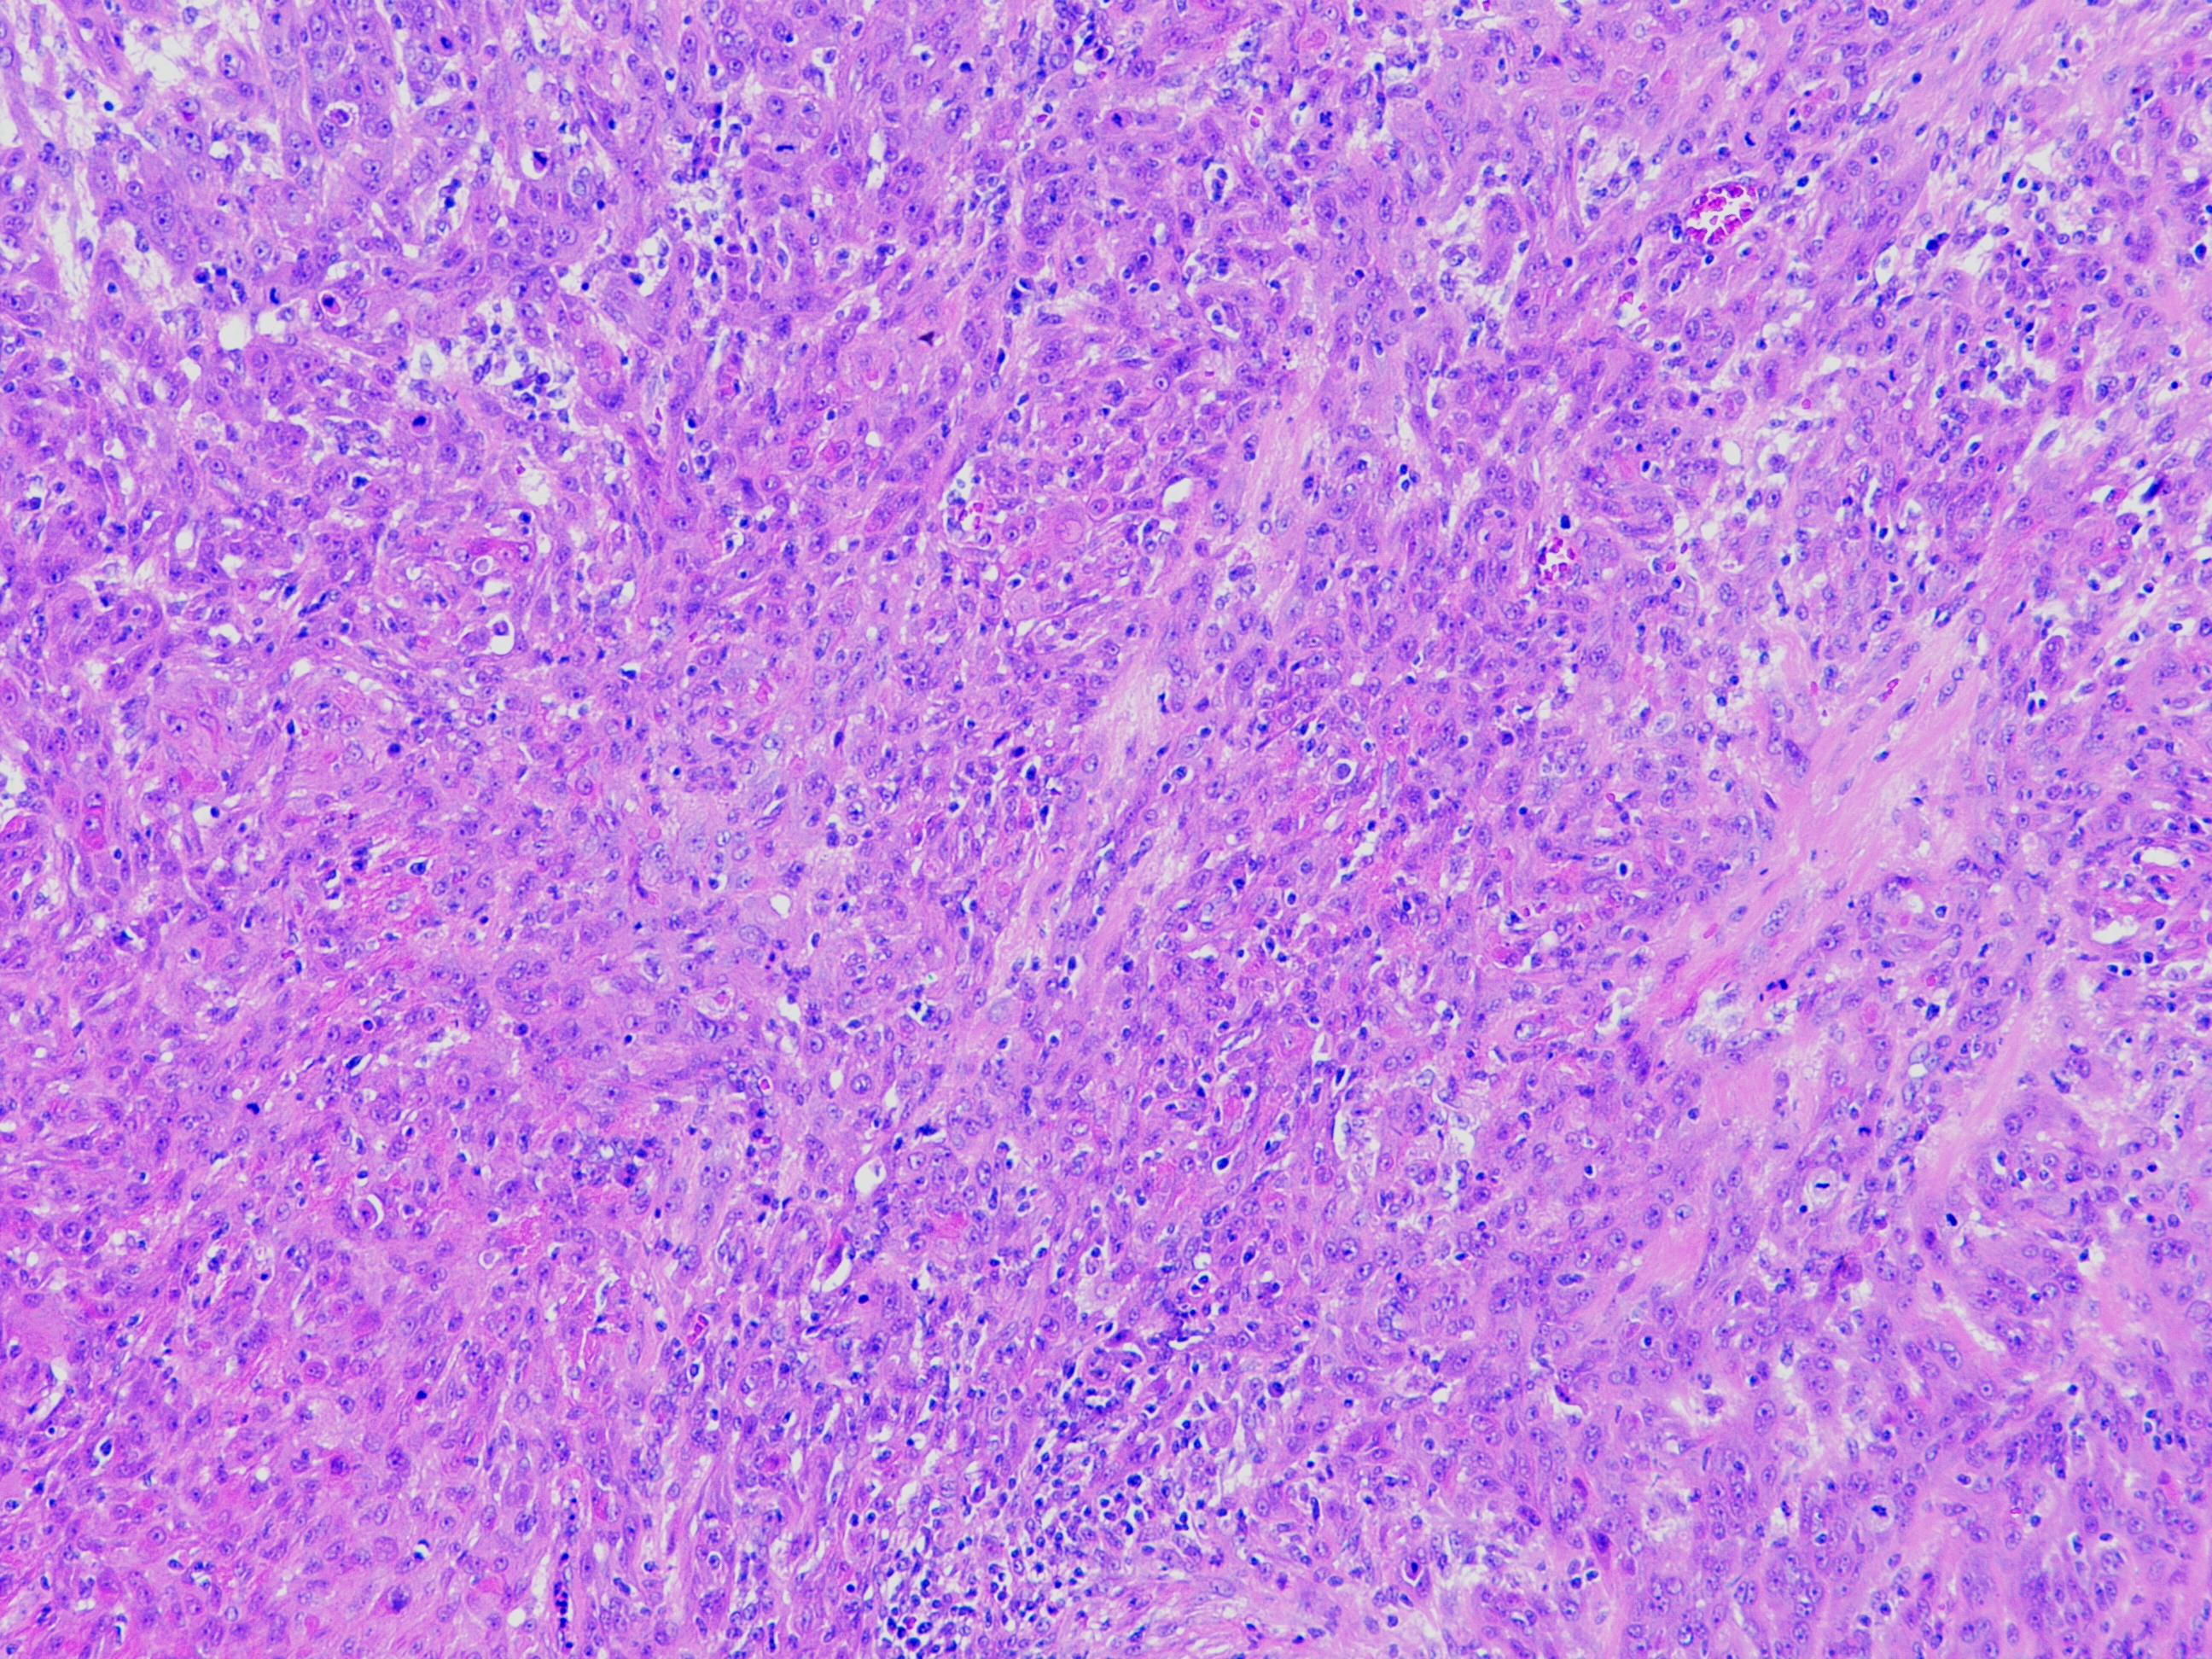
(H&E, original magnification ×100)
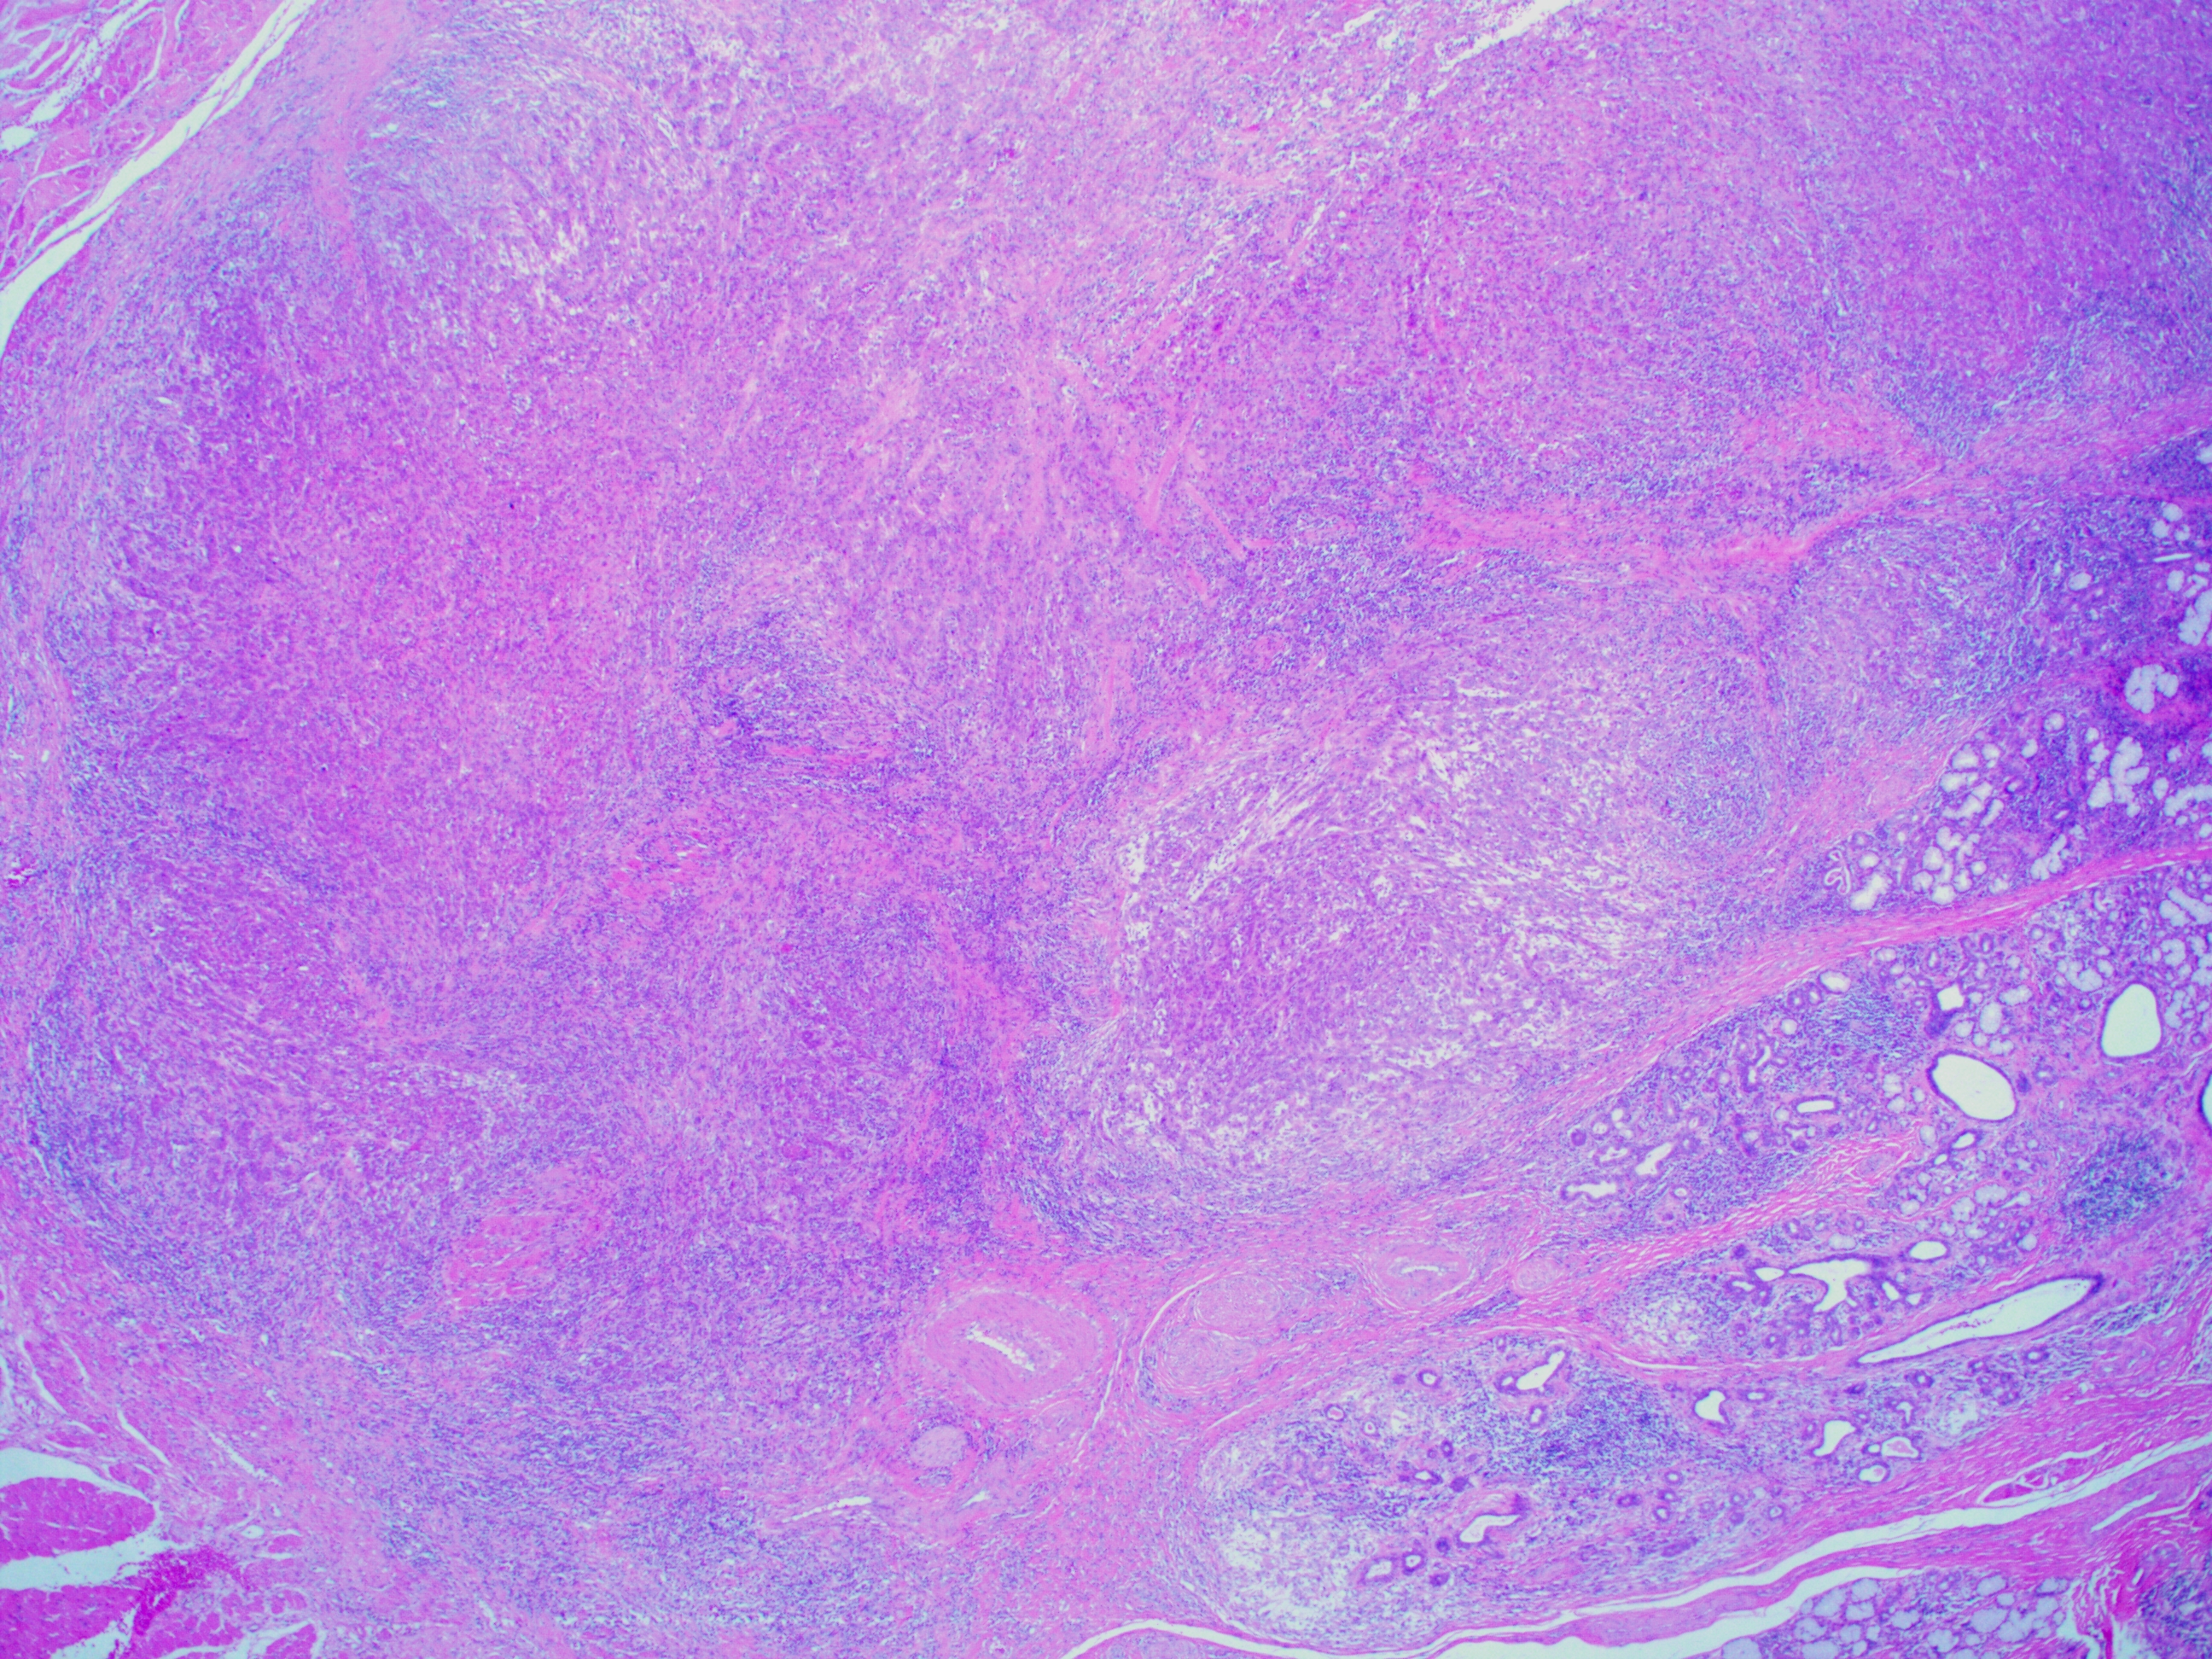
(H&E, original magnification ×20)
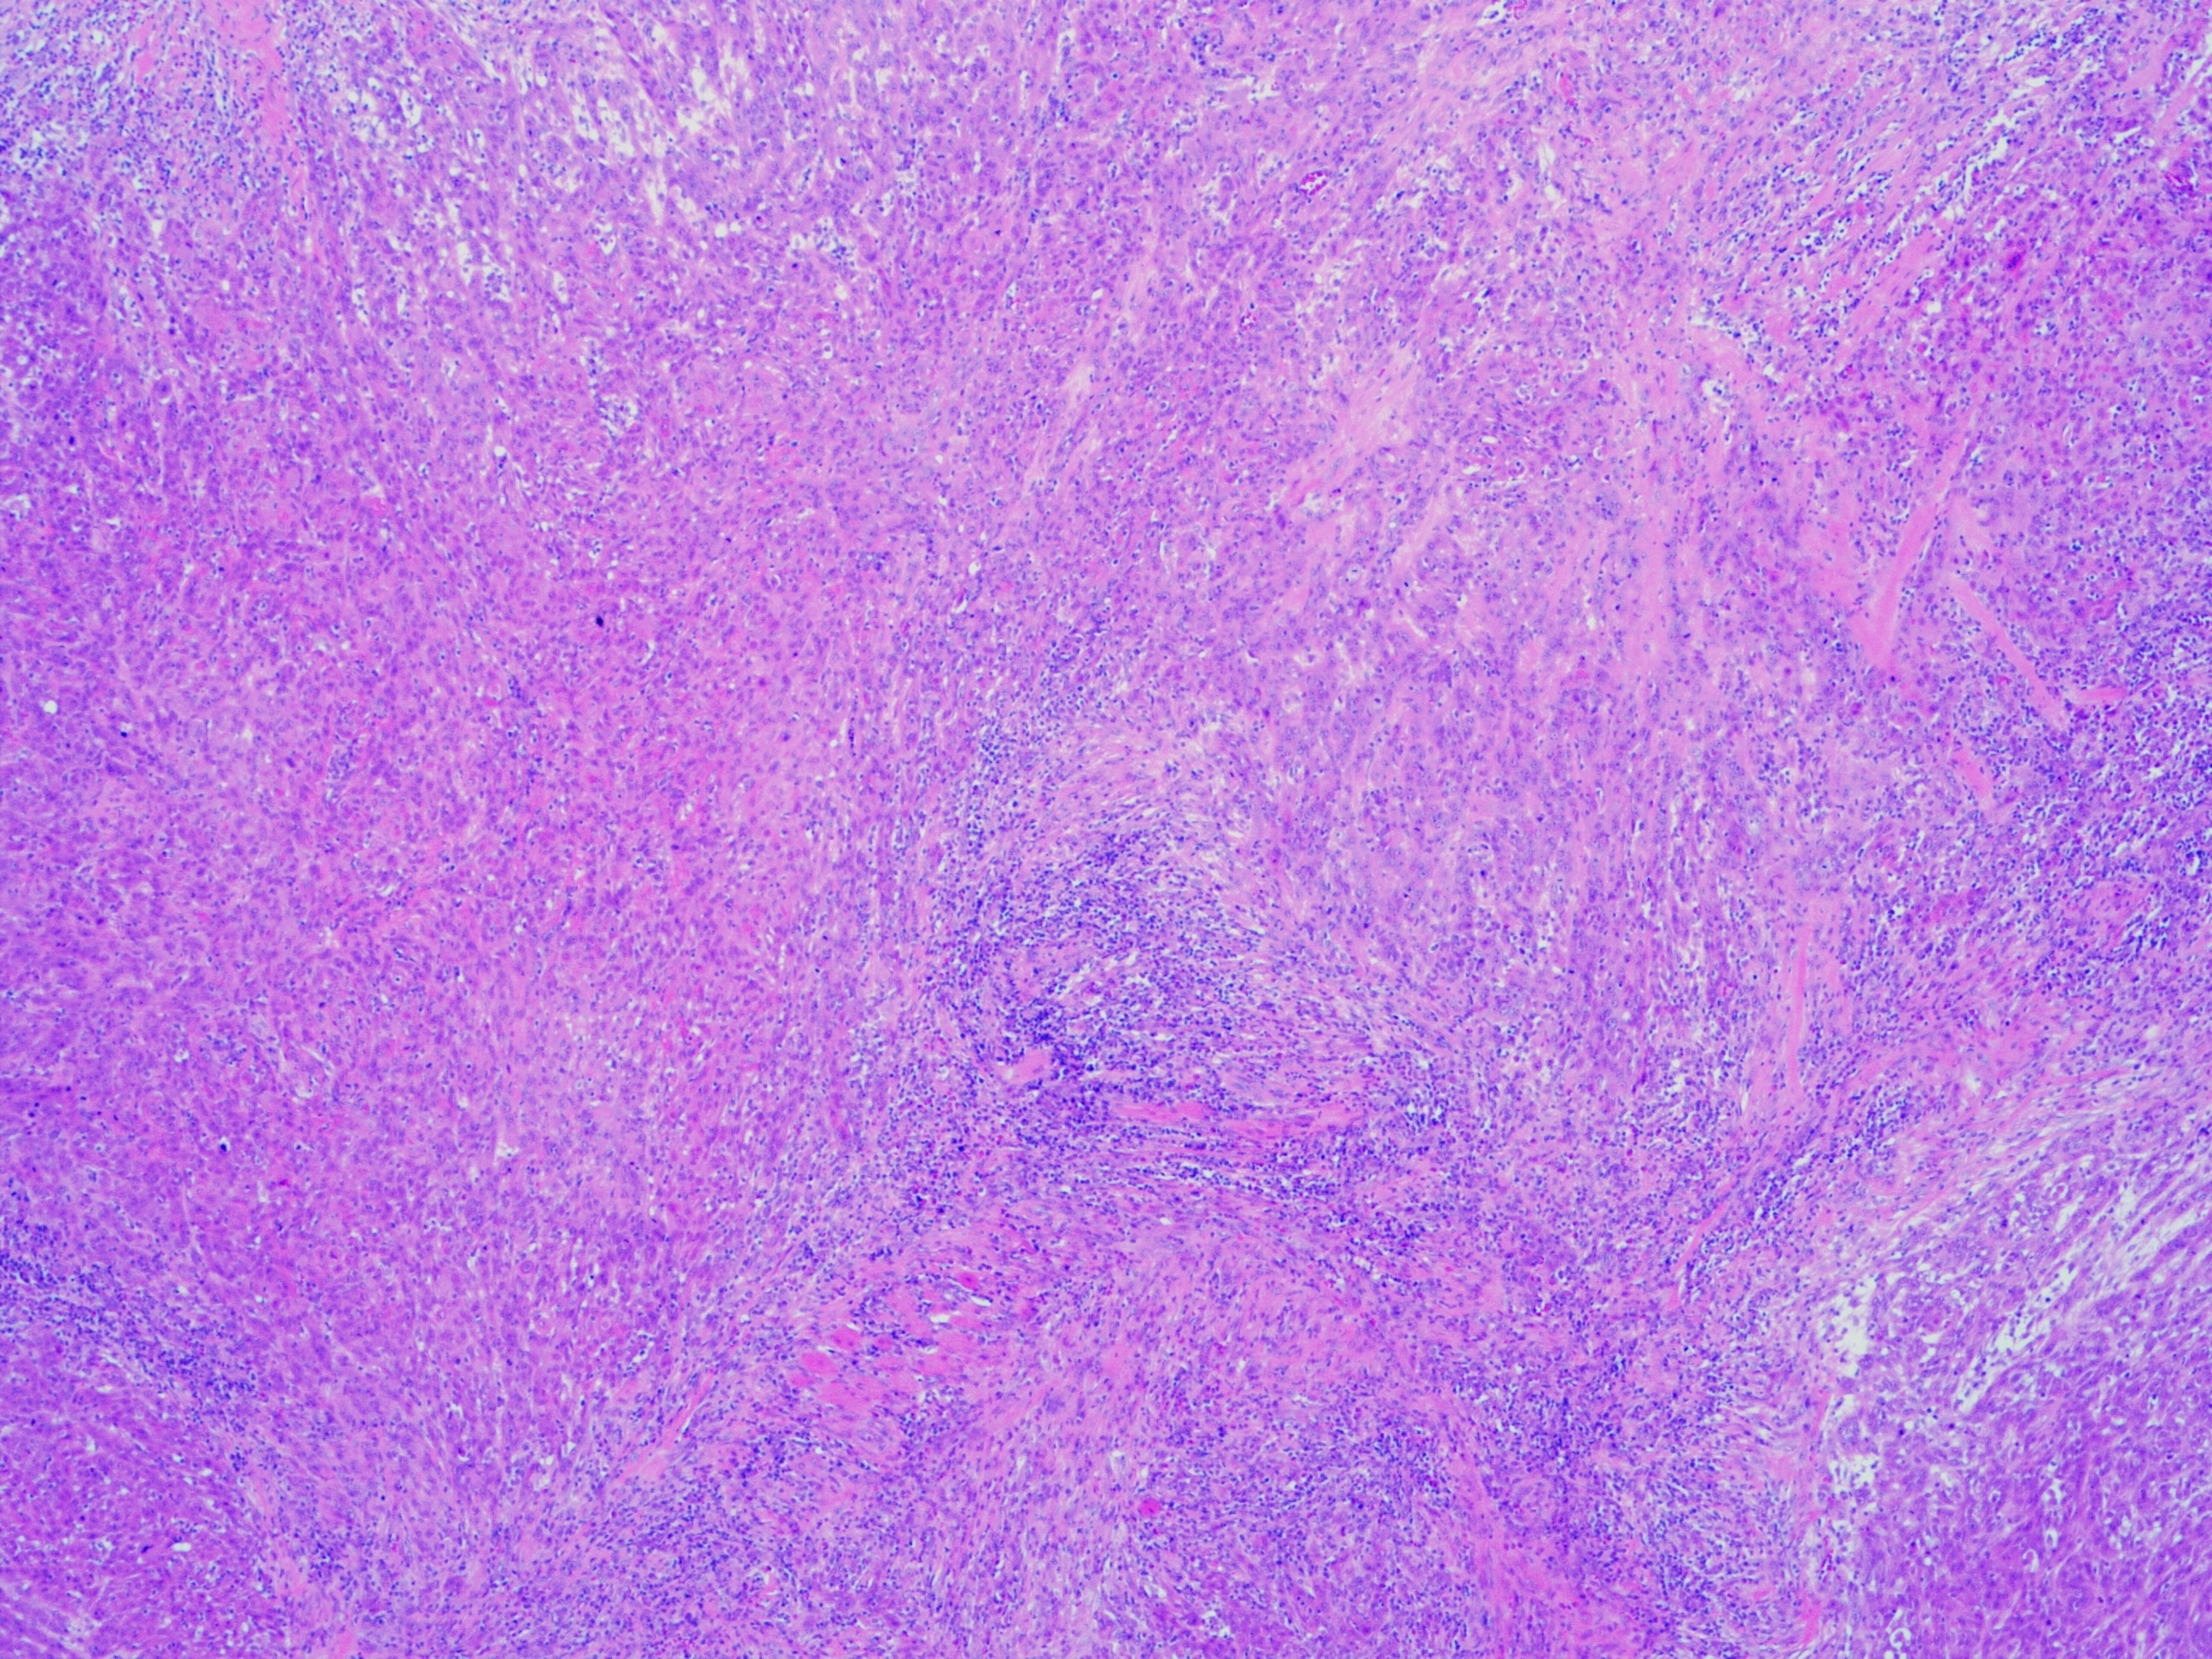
(H&E, original magnification ×40)
Light microscopy, hematoxylin and eosin stain, tissue from the gingiva or jaw. In view is the core of the tumor.
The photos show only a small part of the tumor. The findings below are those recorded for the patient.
Pathology gave a diagnosis of poorly differentiated squamous cell carcinoma (G3). The patient's record lists regional lymph node metastasis. The record shows no vascular invasion or perineural invasion. The surgical margin was recorded as negative.